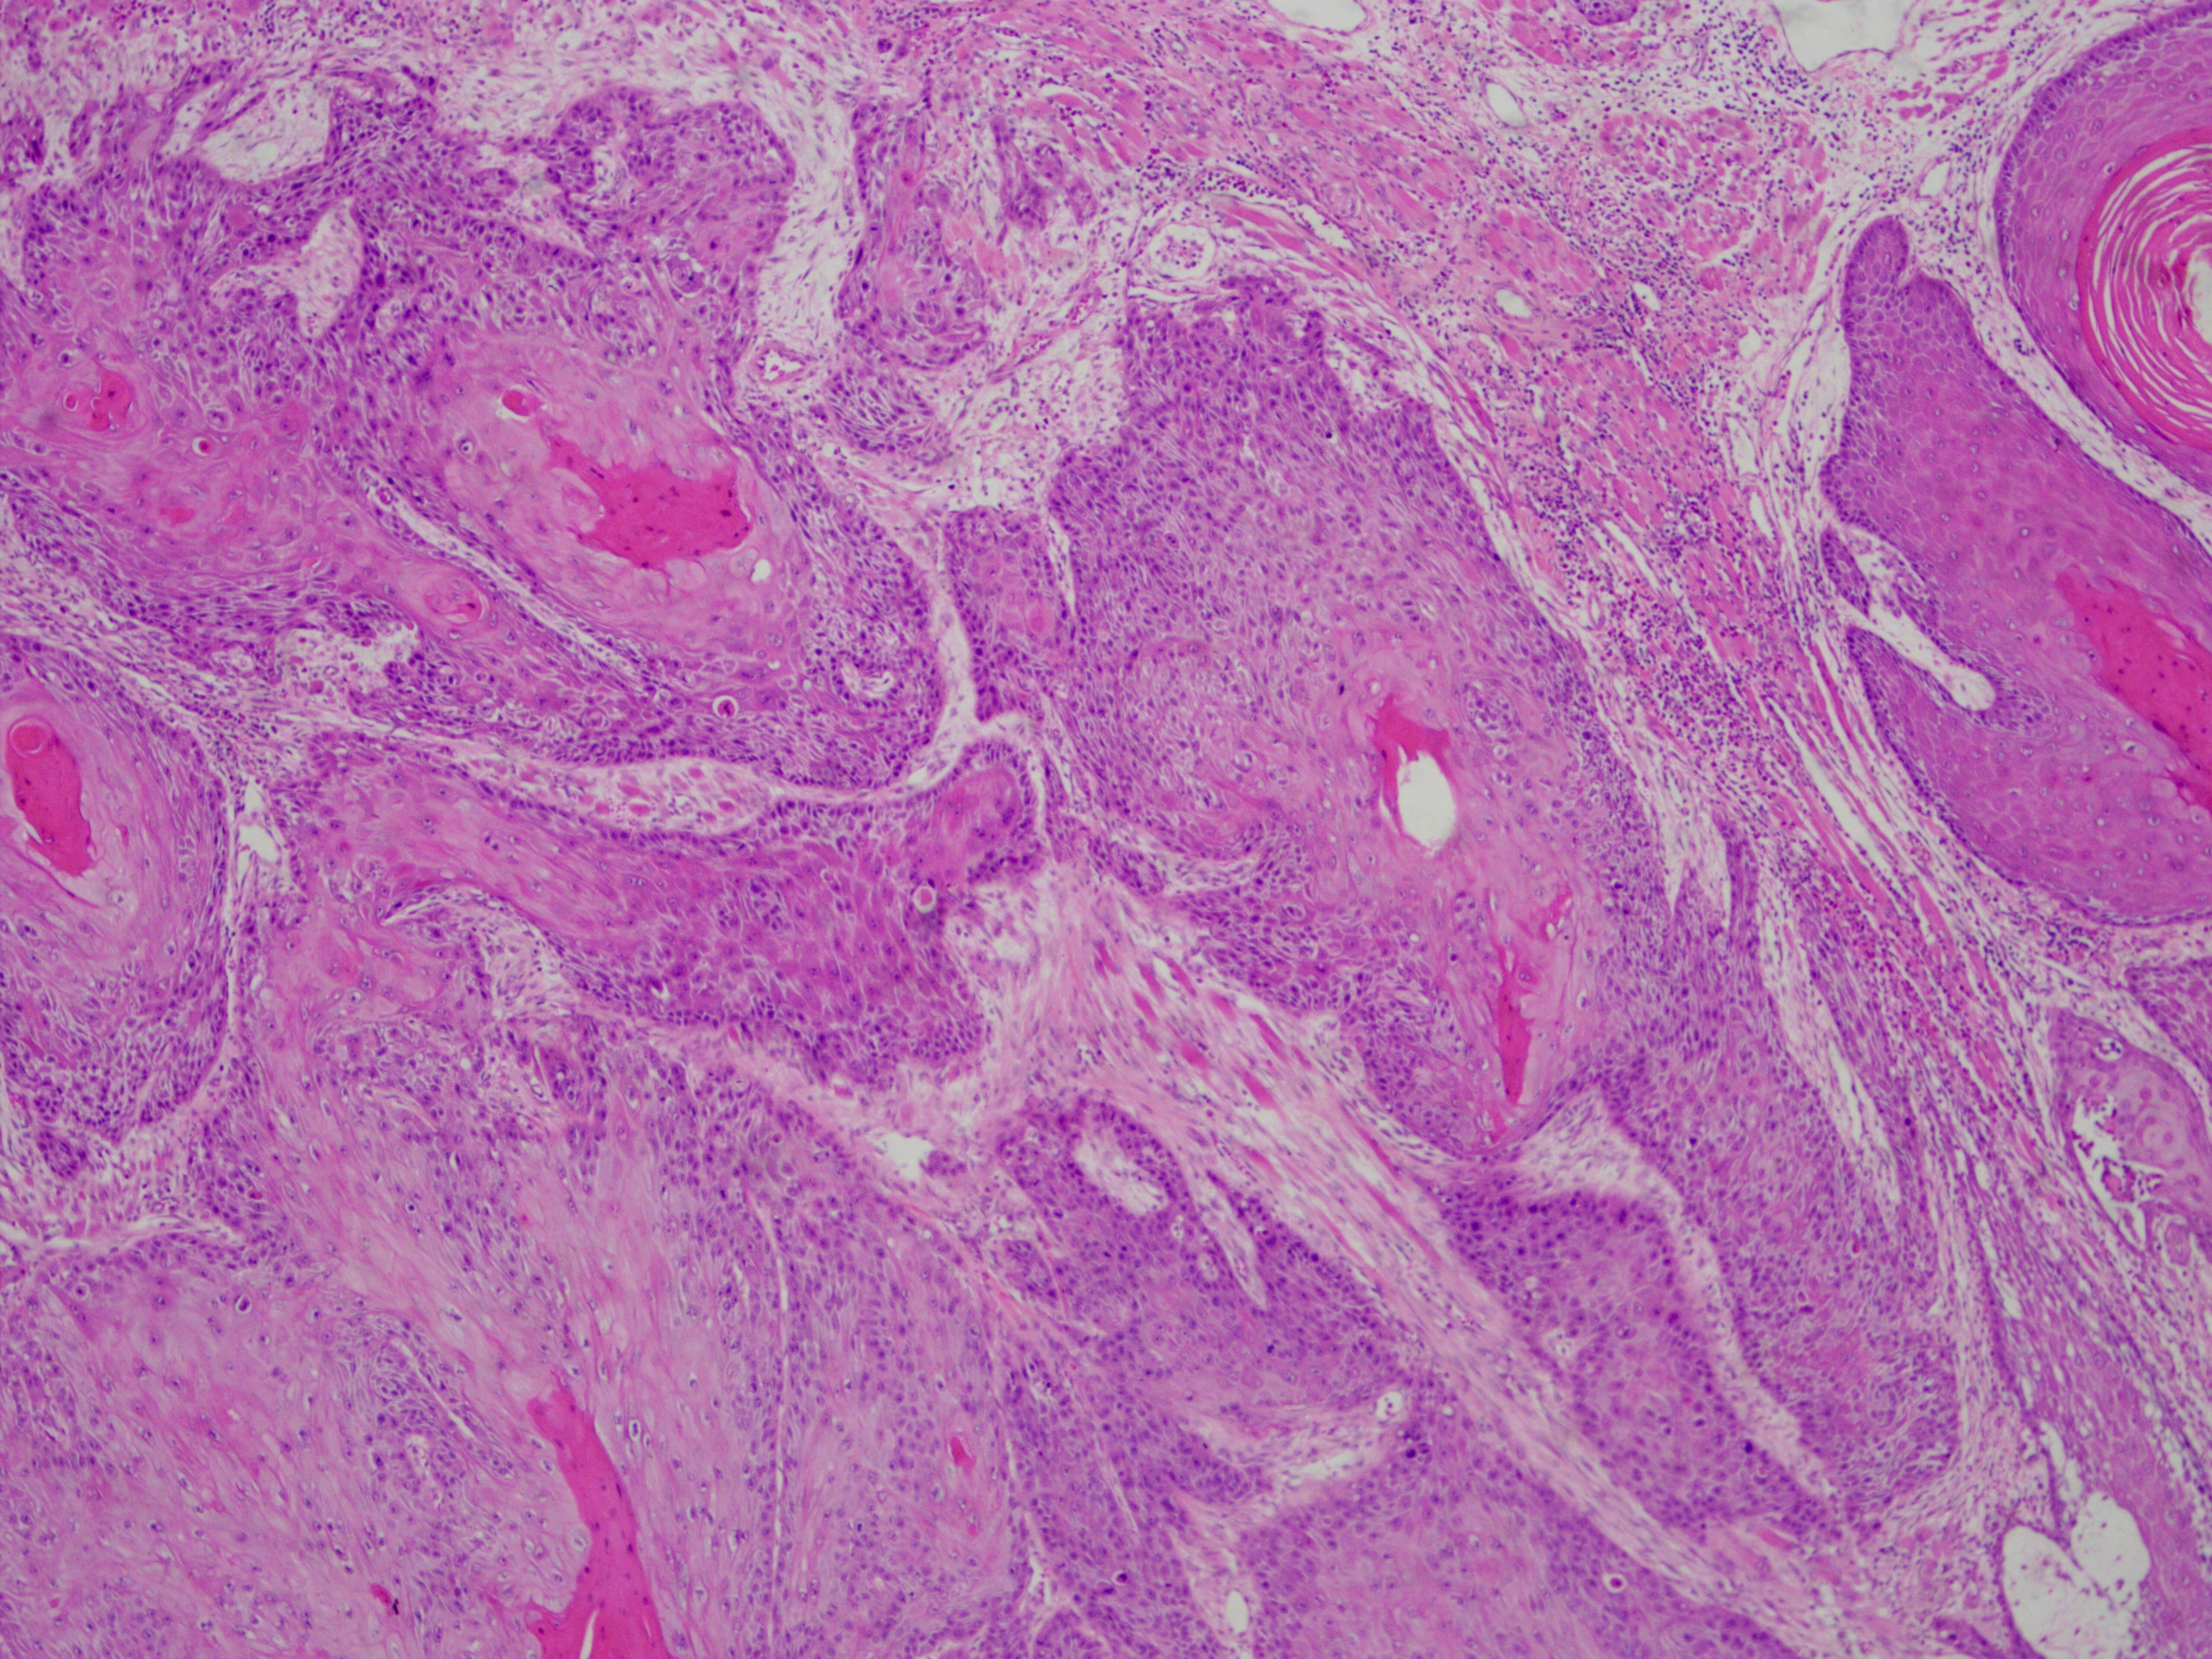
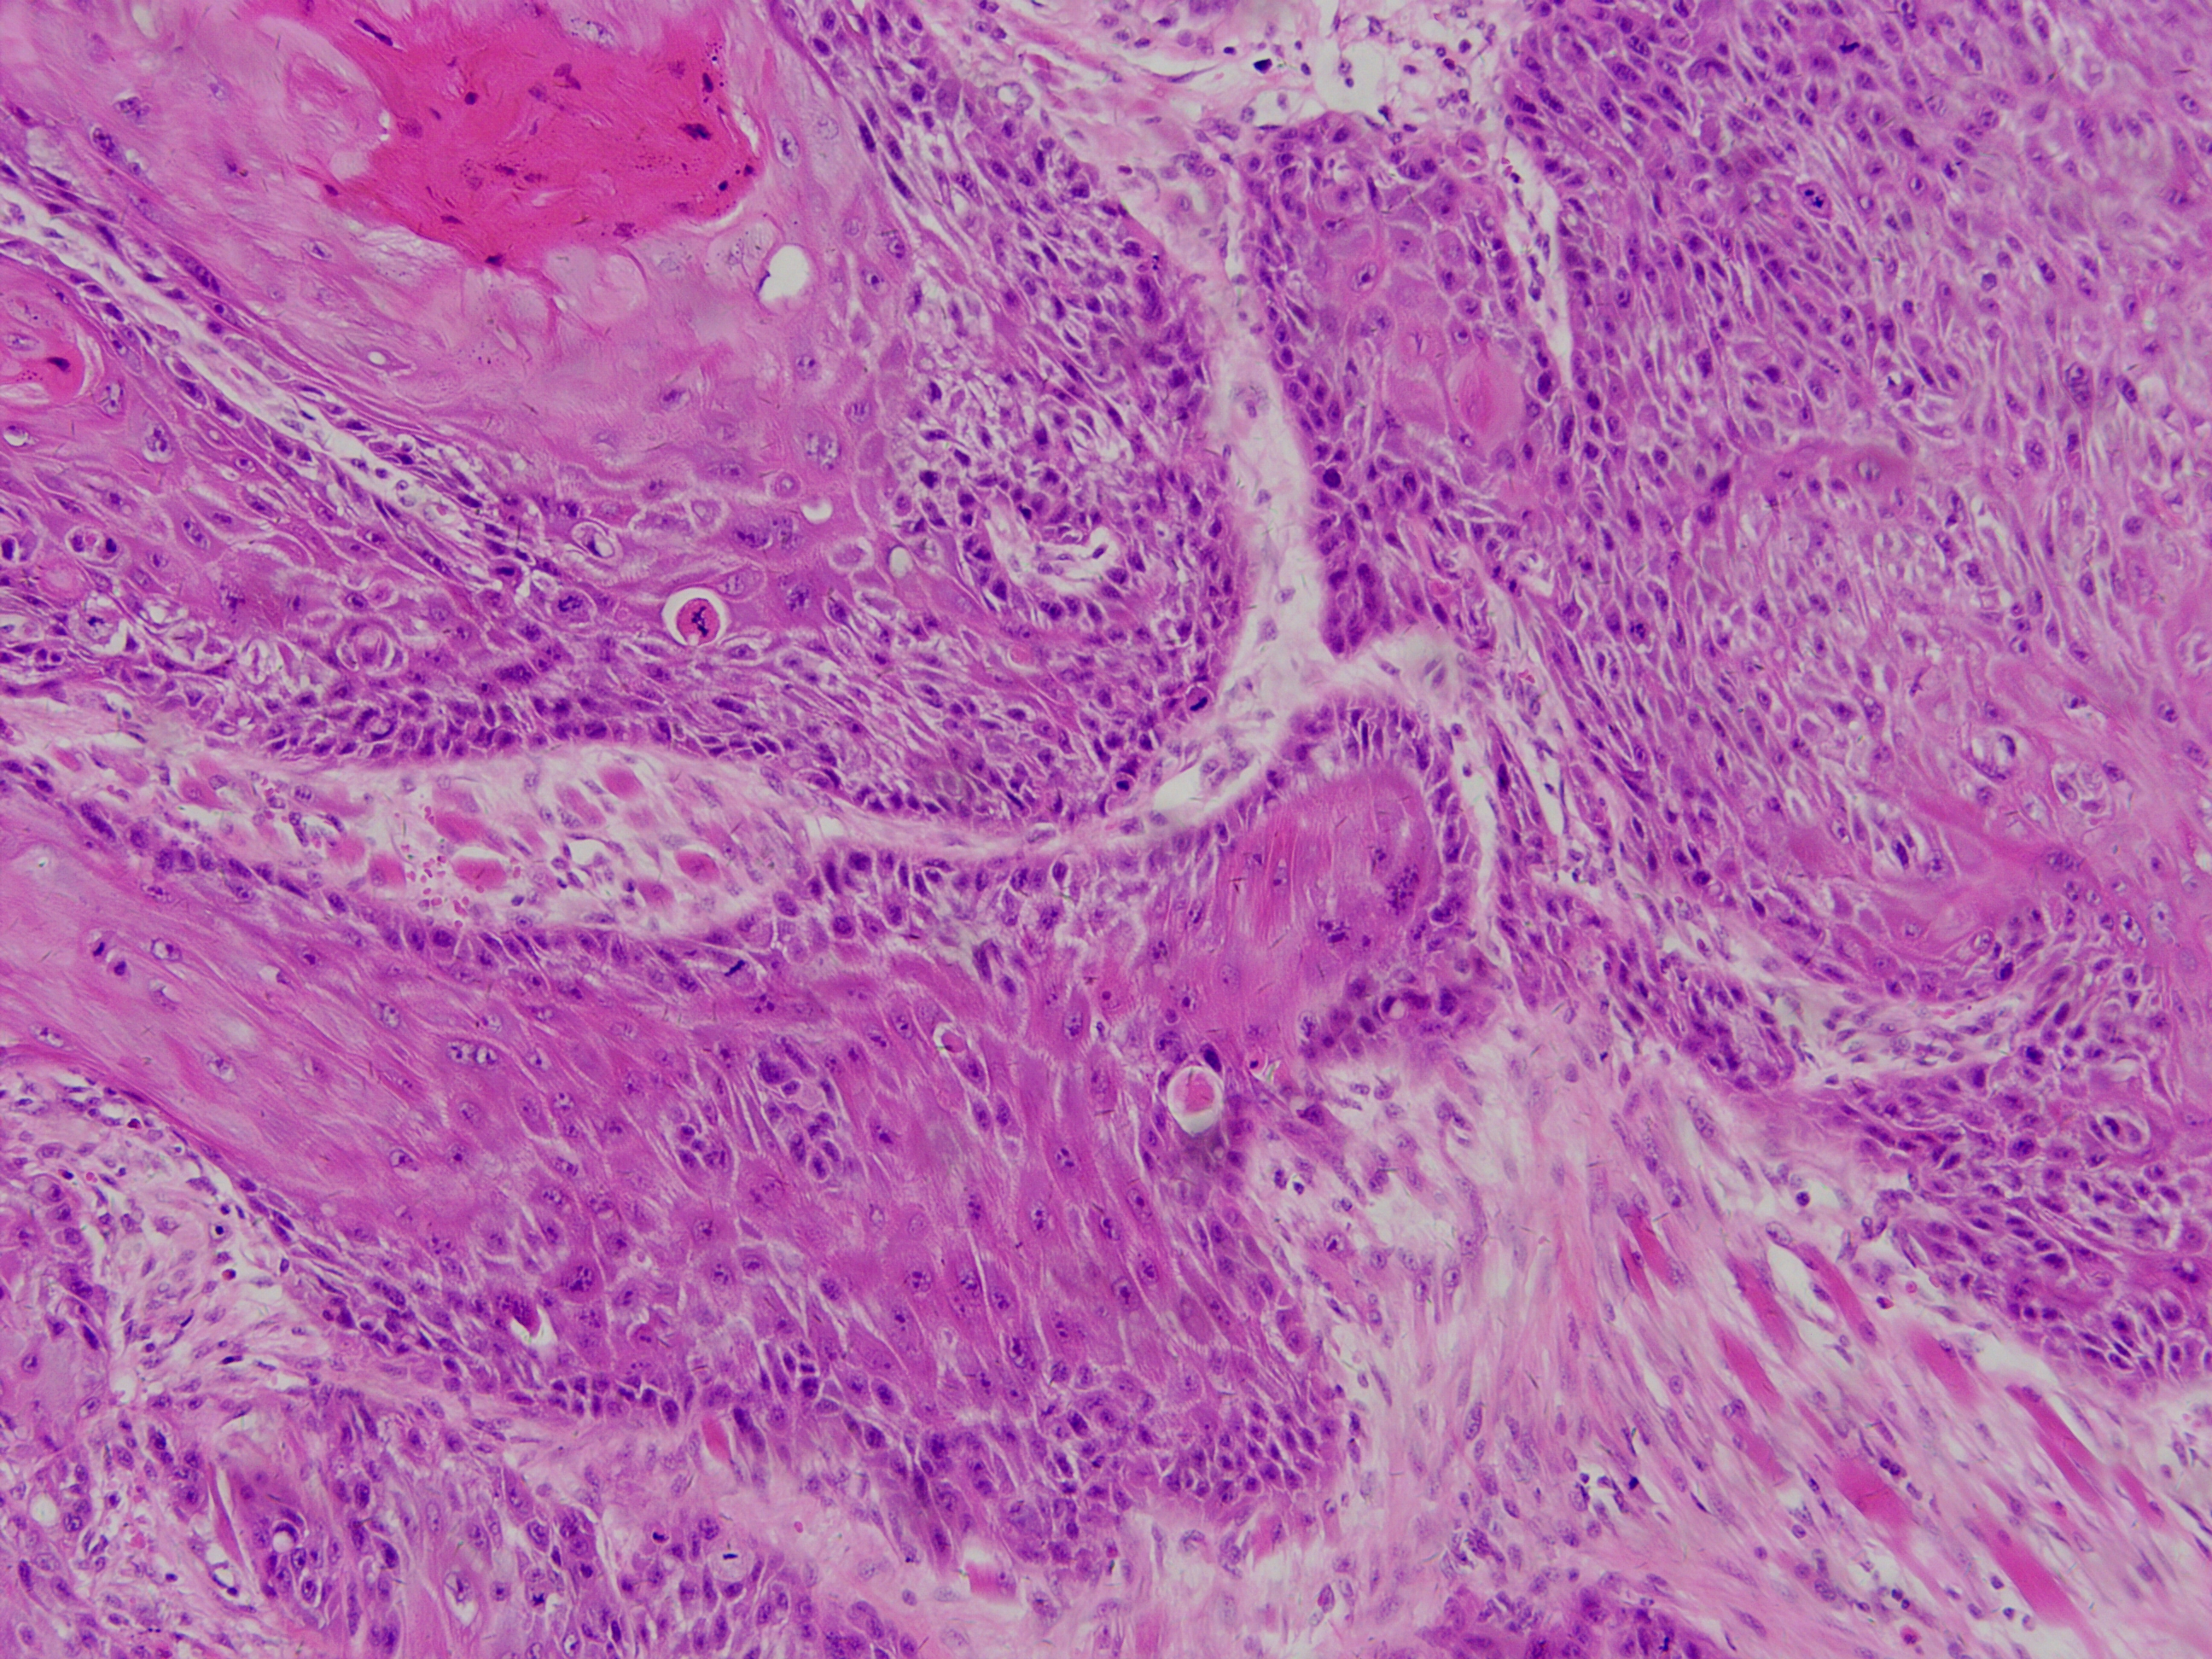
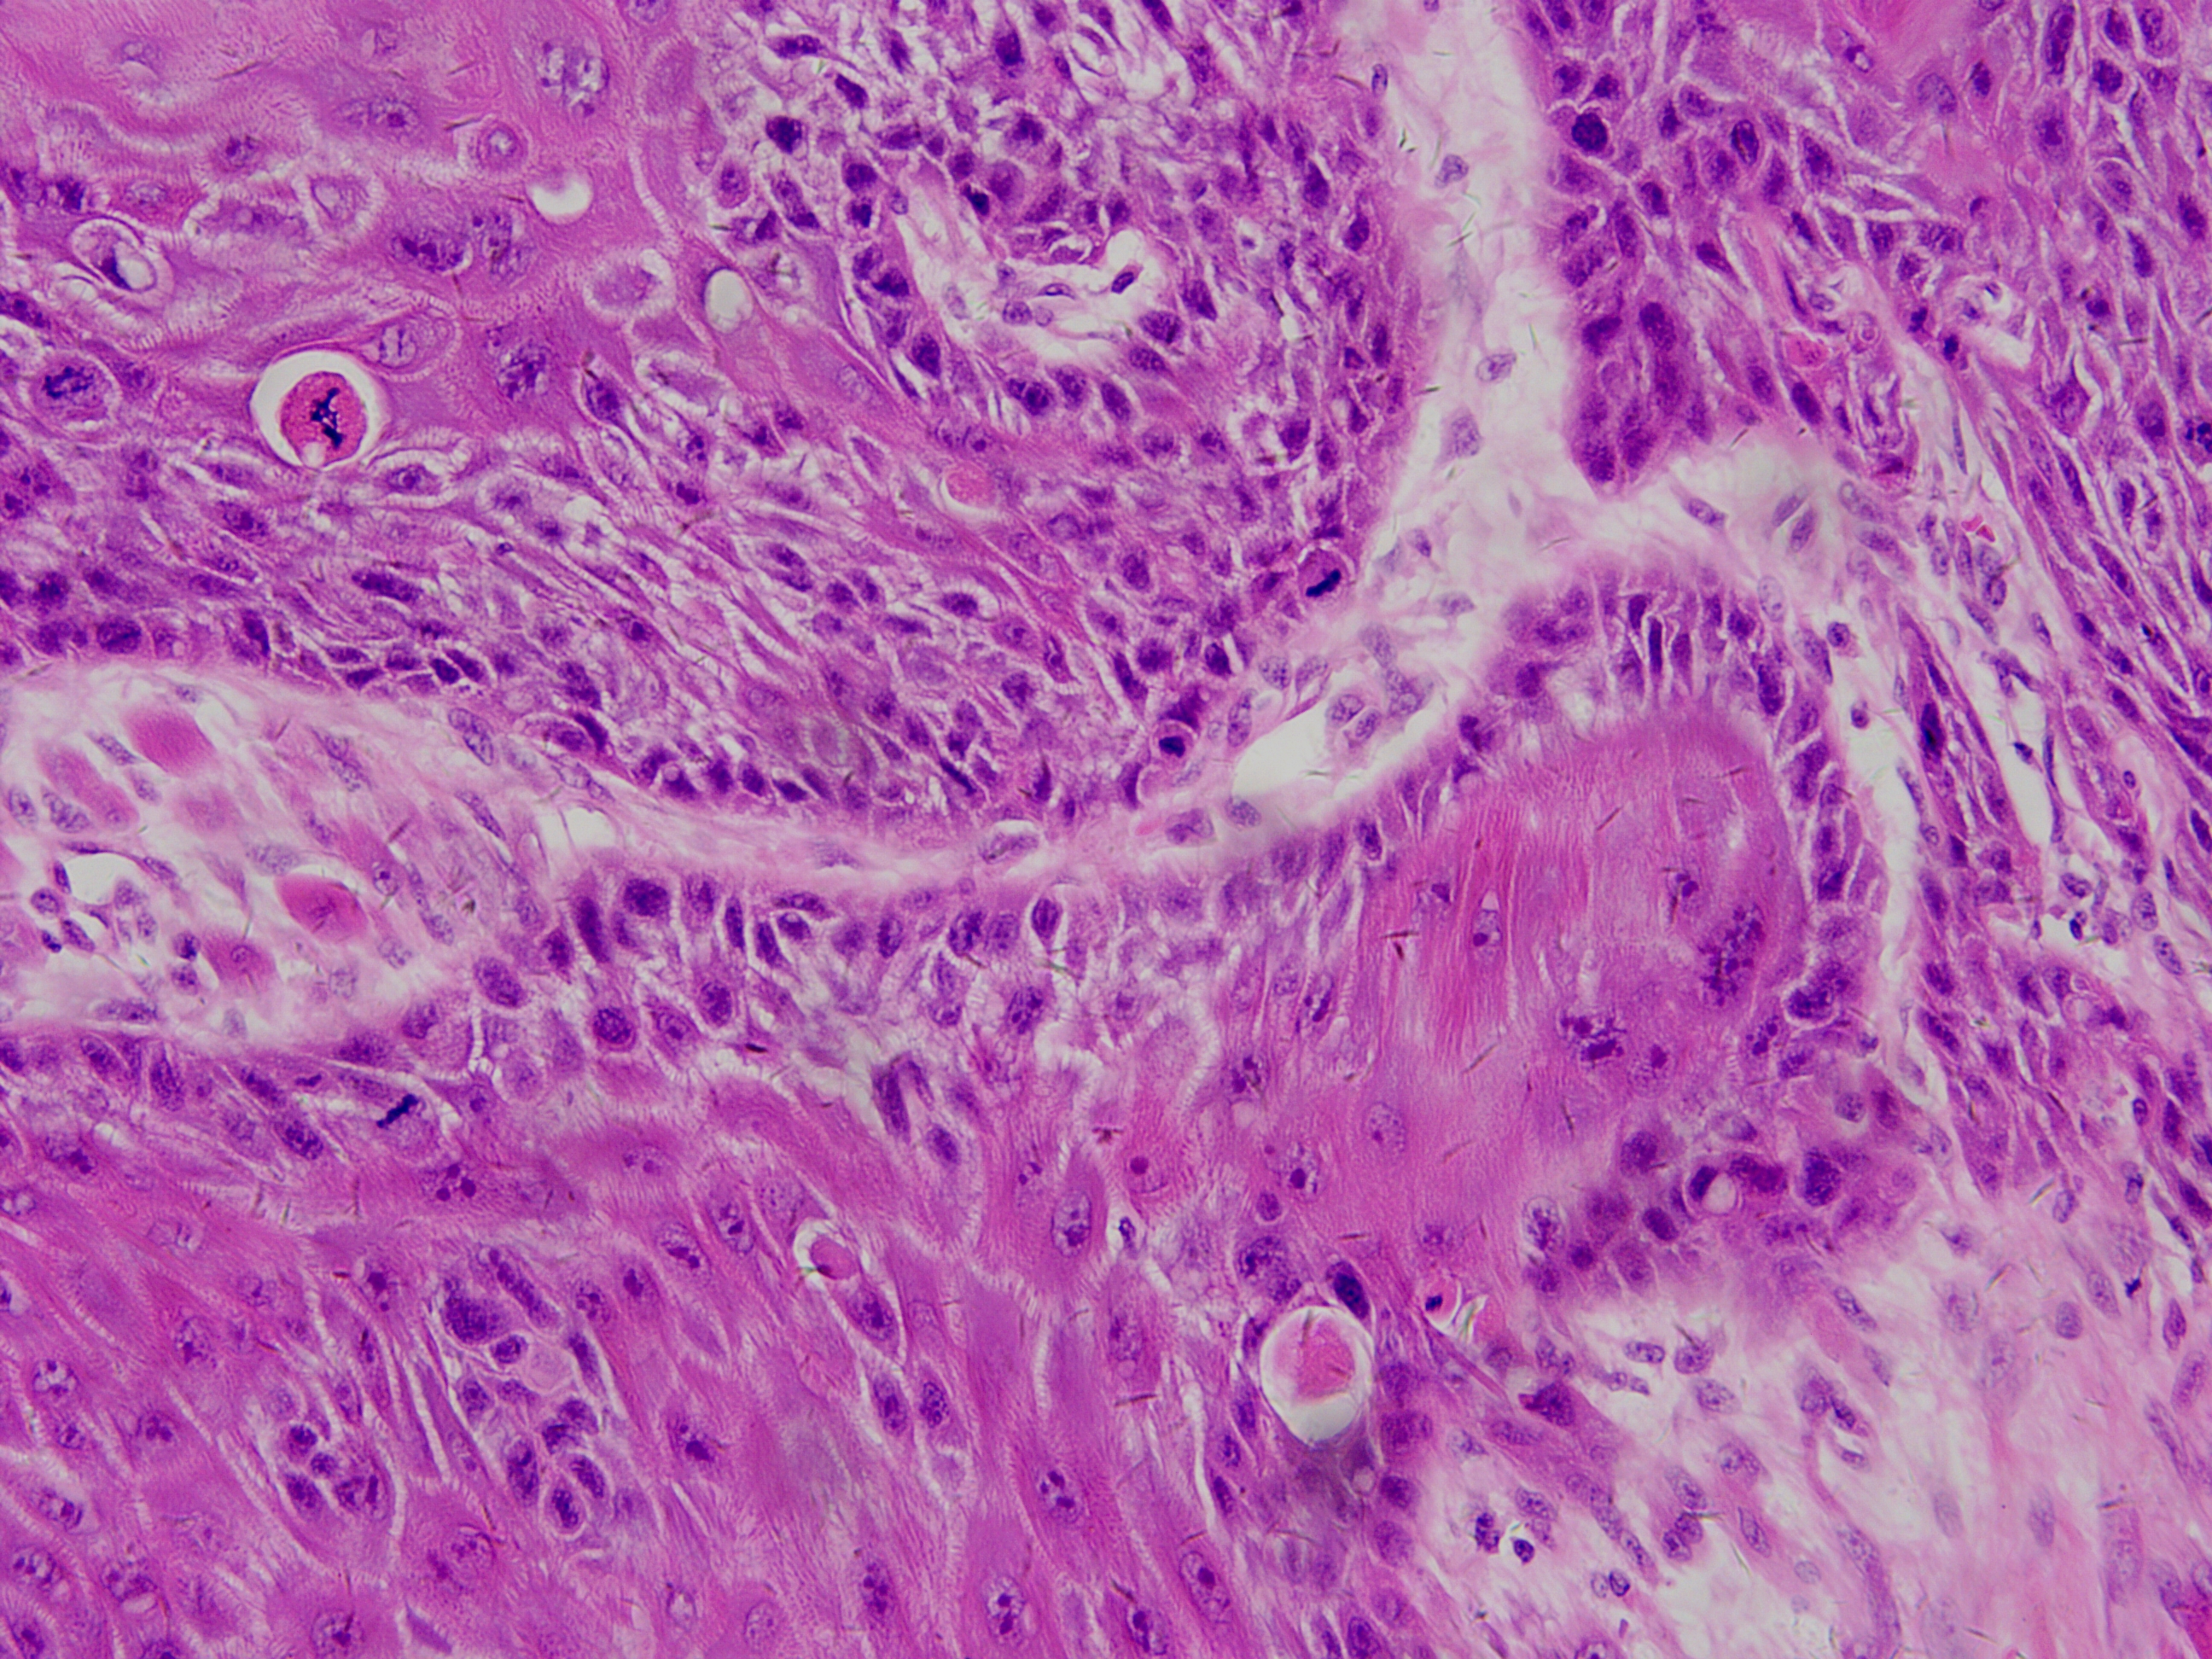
Three views of one area at ×40, ×100 and ×200, in that order: a lesion removed from the tongue, stained with H&E, showing the center of the lesion.
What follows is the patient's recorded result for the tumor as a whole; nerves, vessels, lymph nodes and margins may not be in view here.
The recorded diagnosis is well differentiated oral squamous cell carcinoma. The record does not list vascular invasion, perineural invasion (PNI) or lymph node metastasis. The surgical margin was clear of tumor.